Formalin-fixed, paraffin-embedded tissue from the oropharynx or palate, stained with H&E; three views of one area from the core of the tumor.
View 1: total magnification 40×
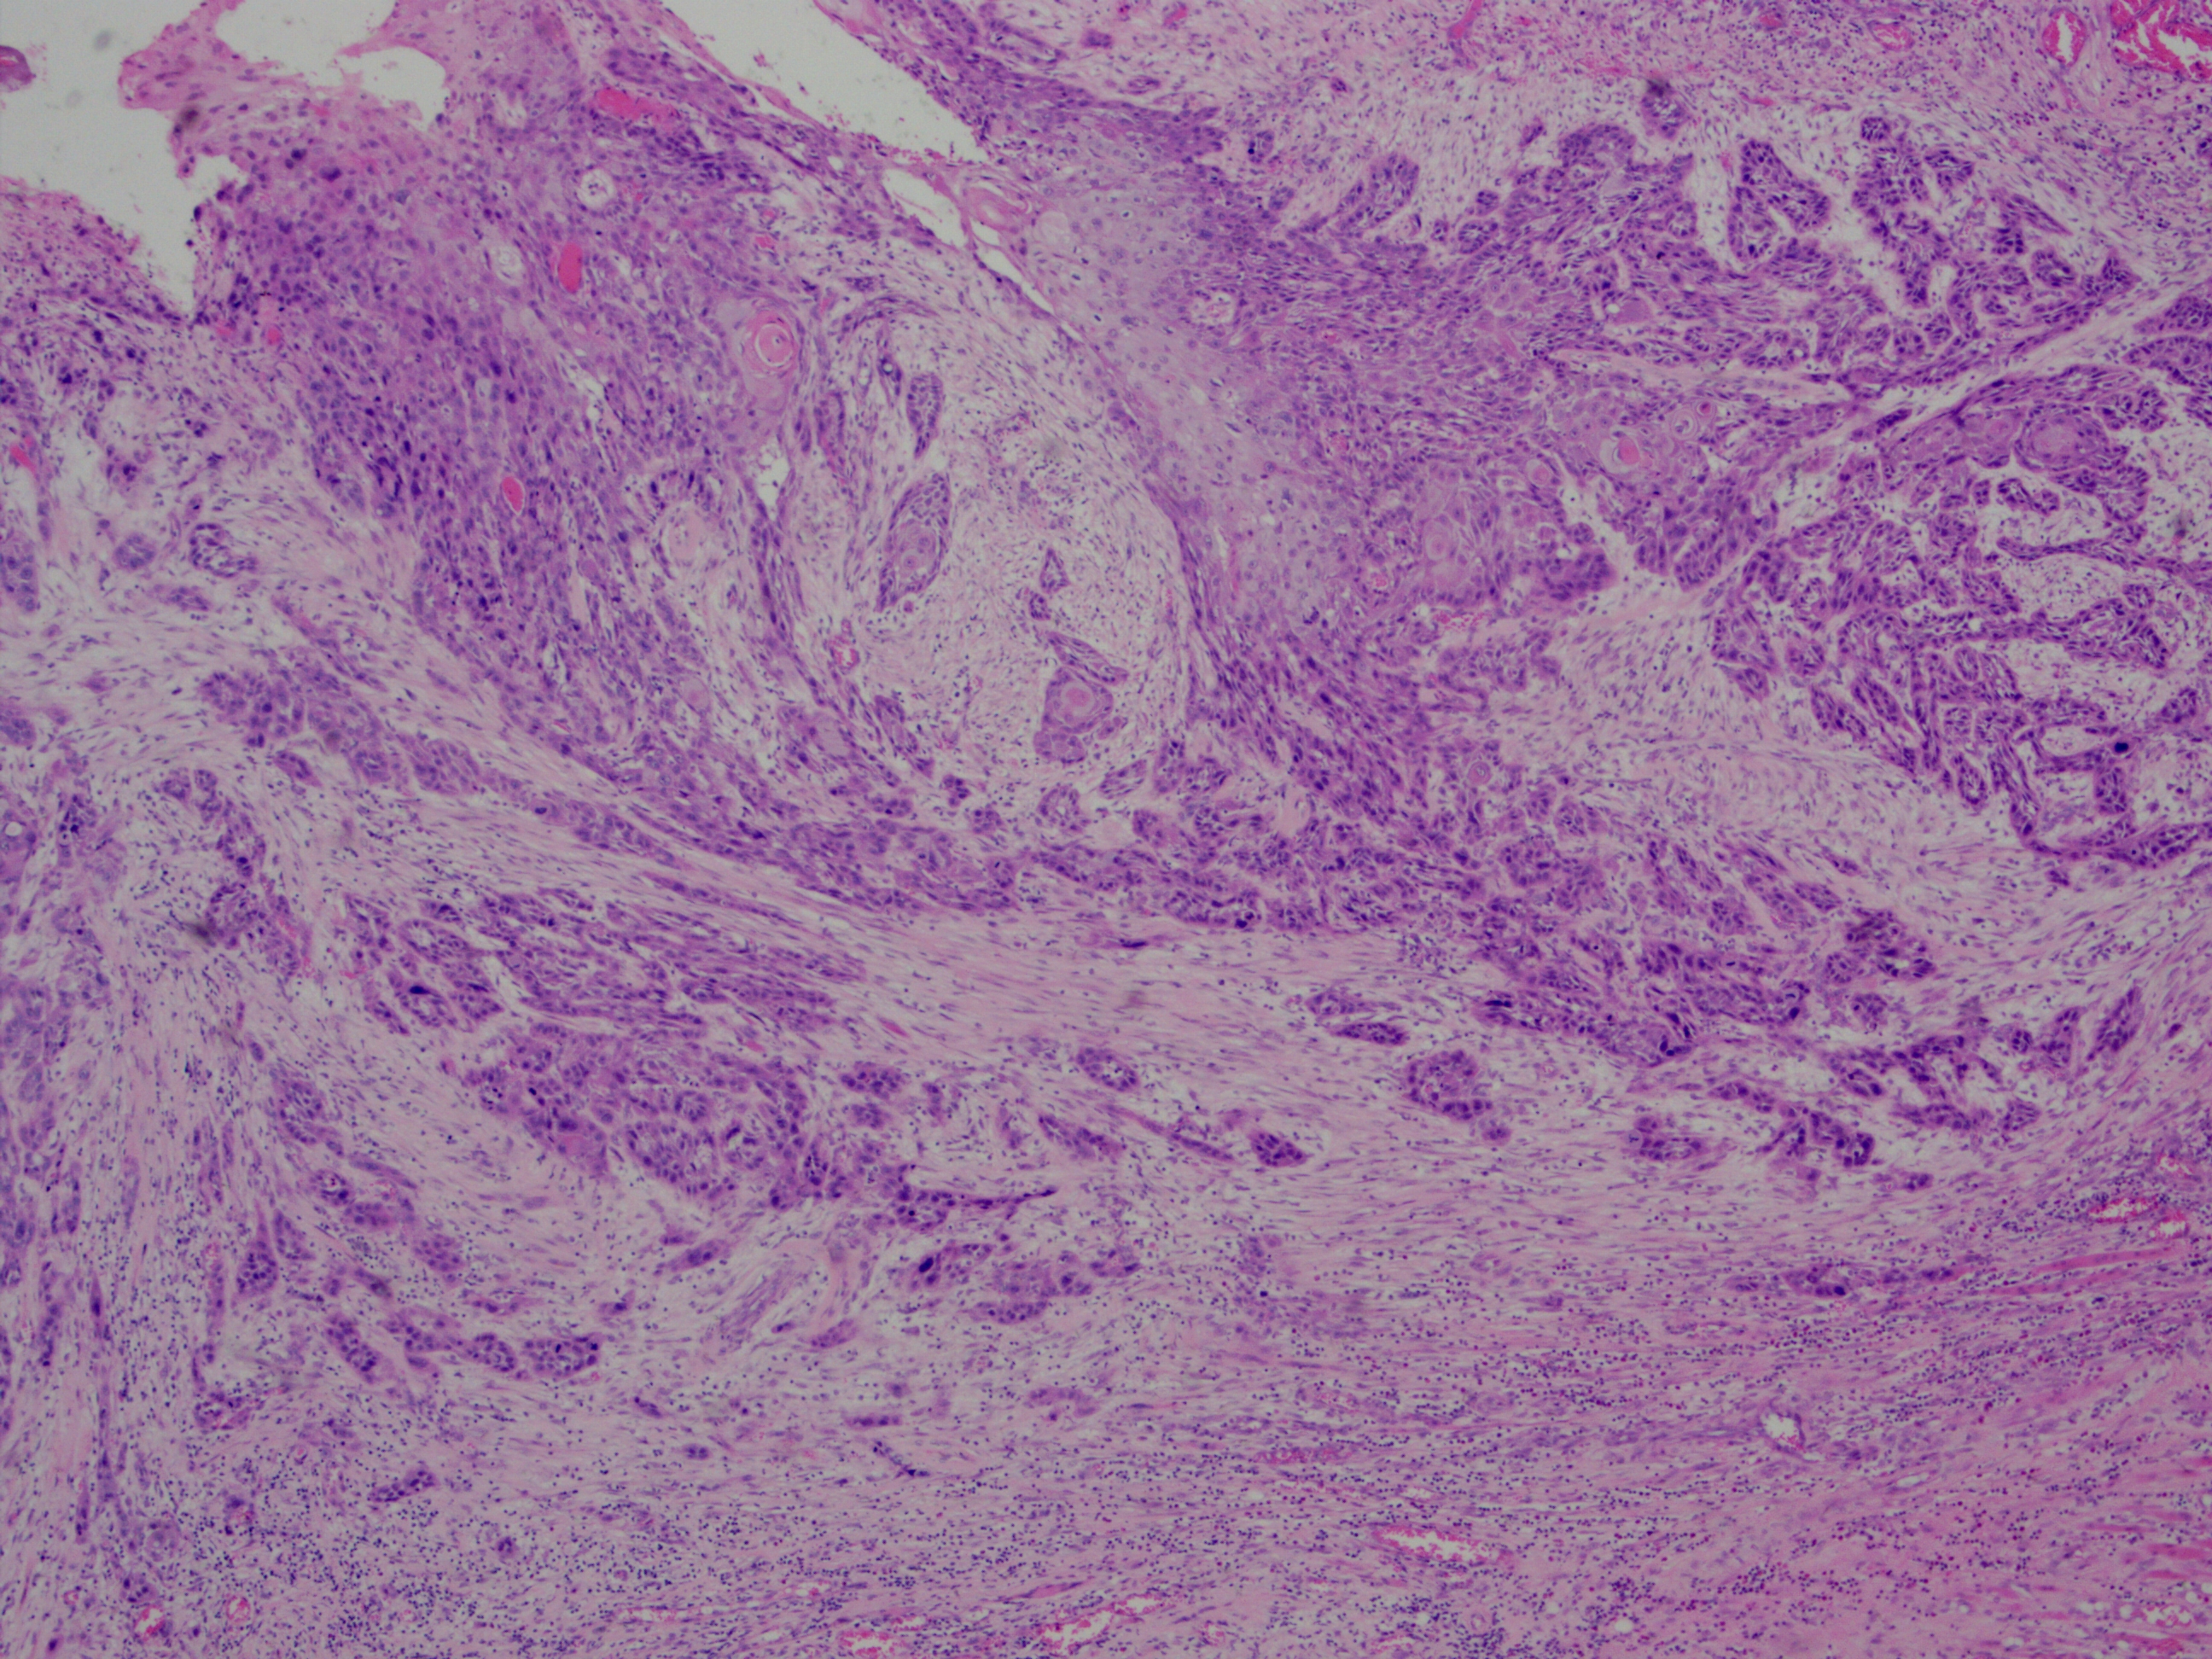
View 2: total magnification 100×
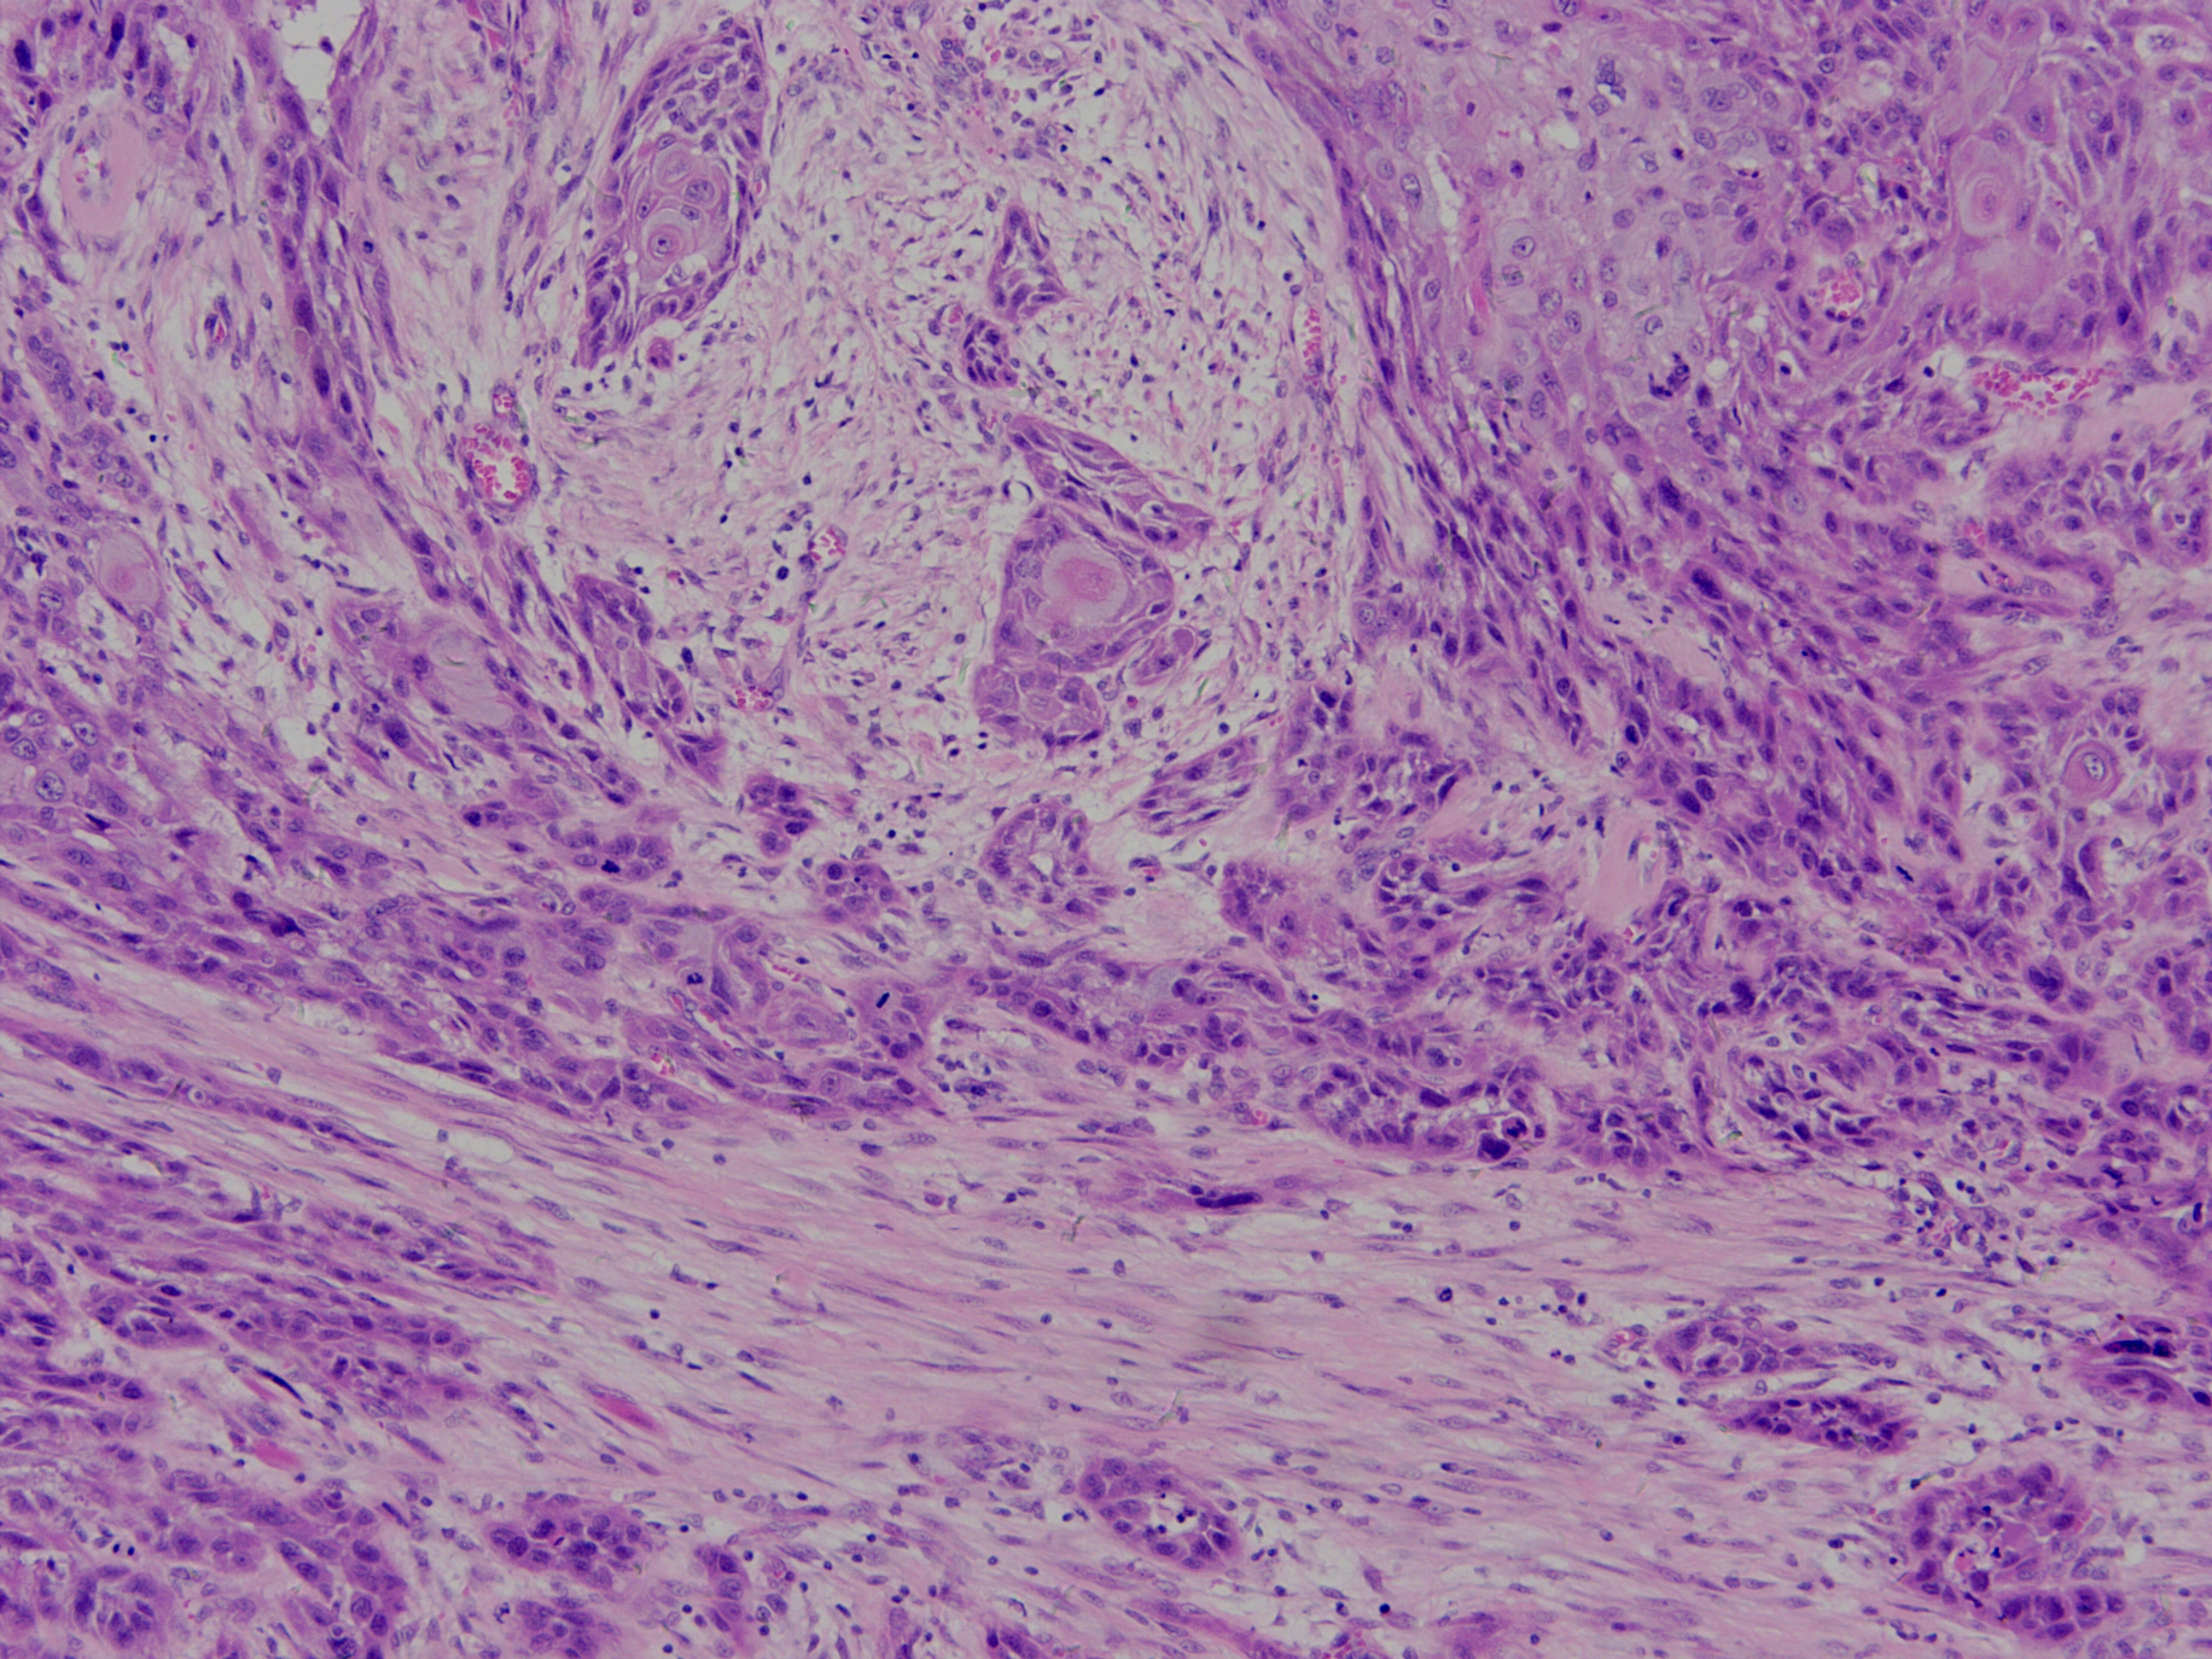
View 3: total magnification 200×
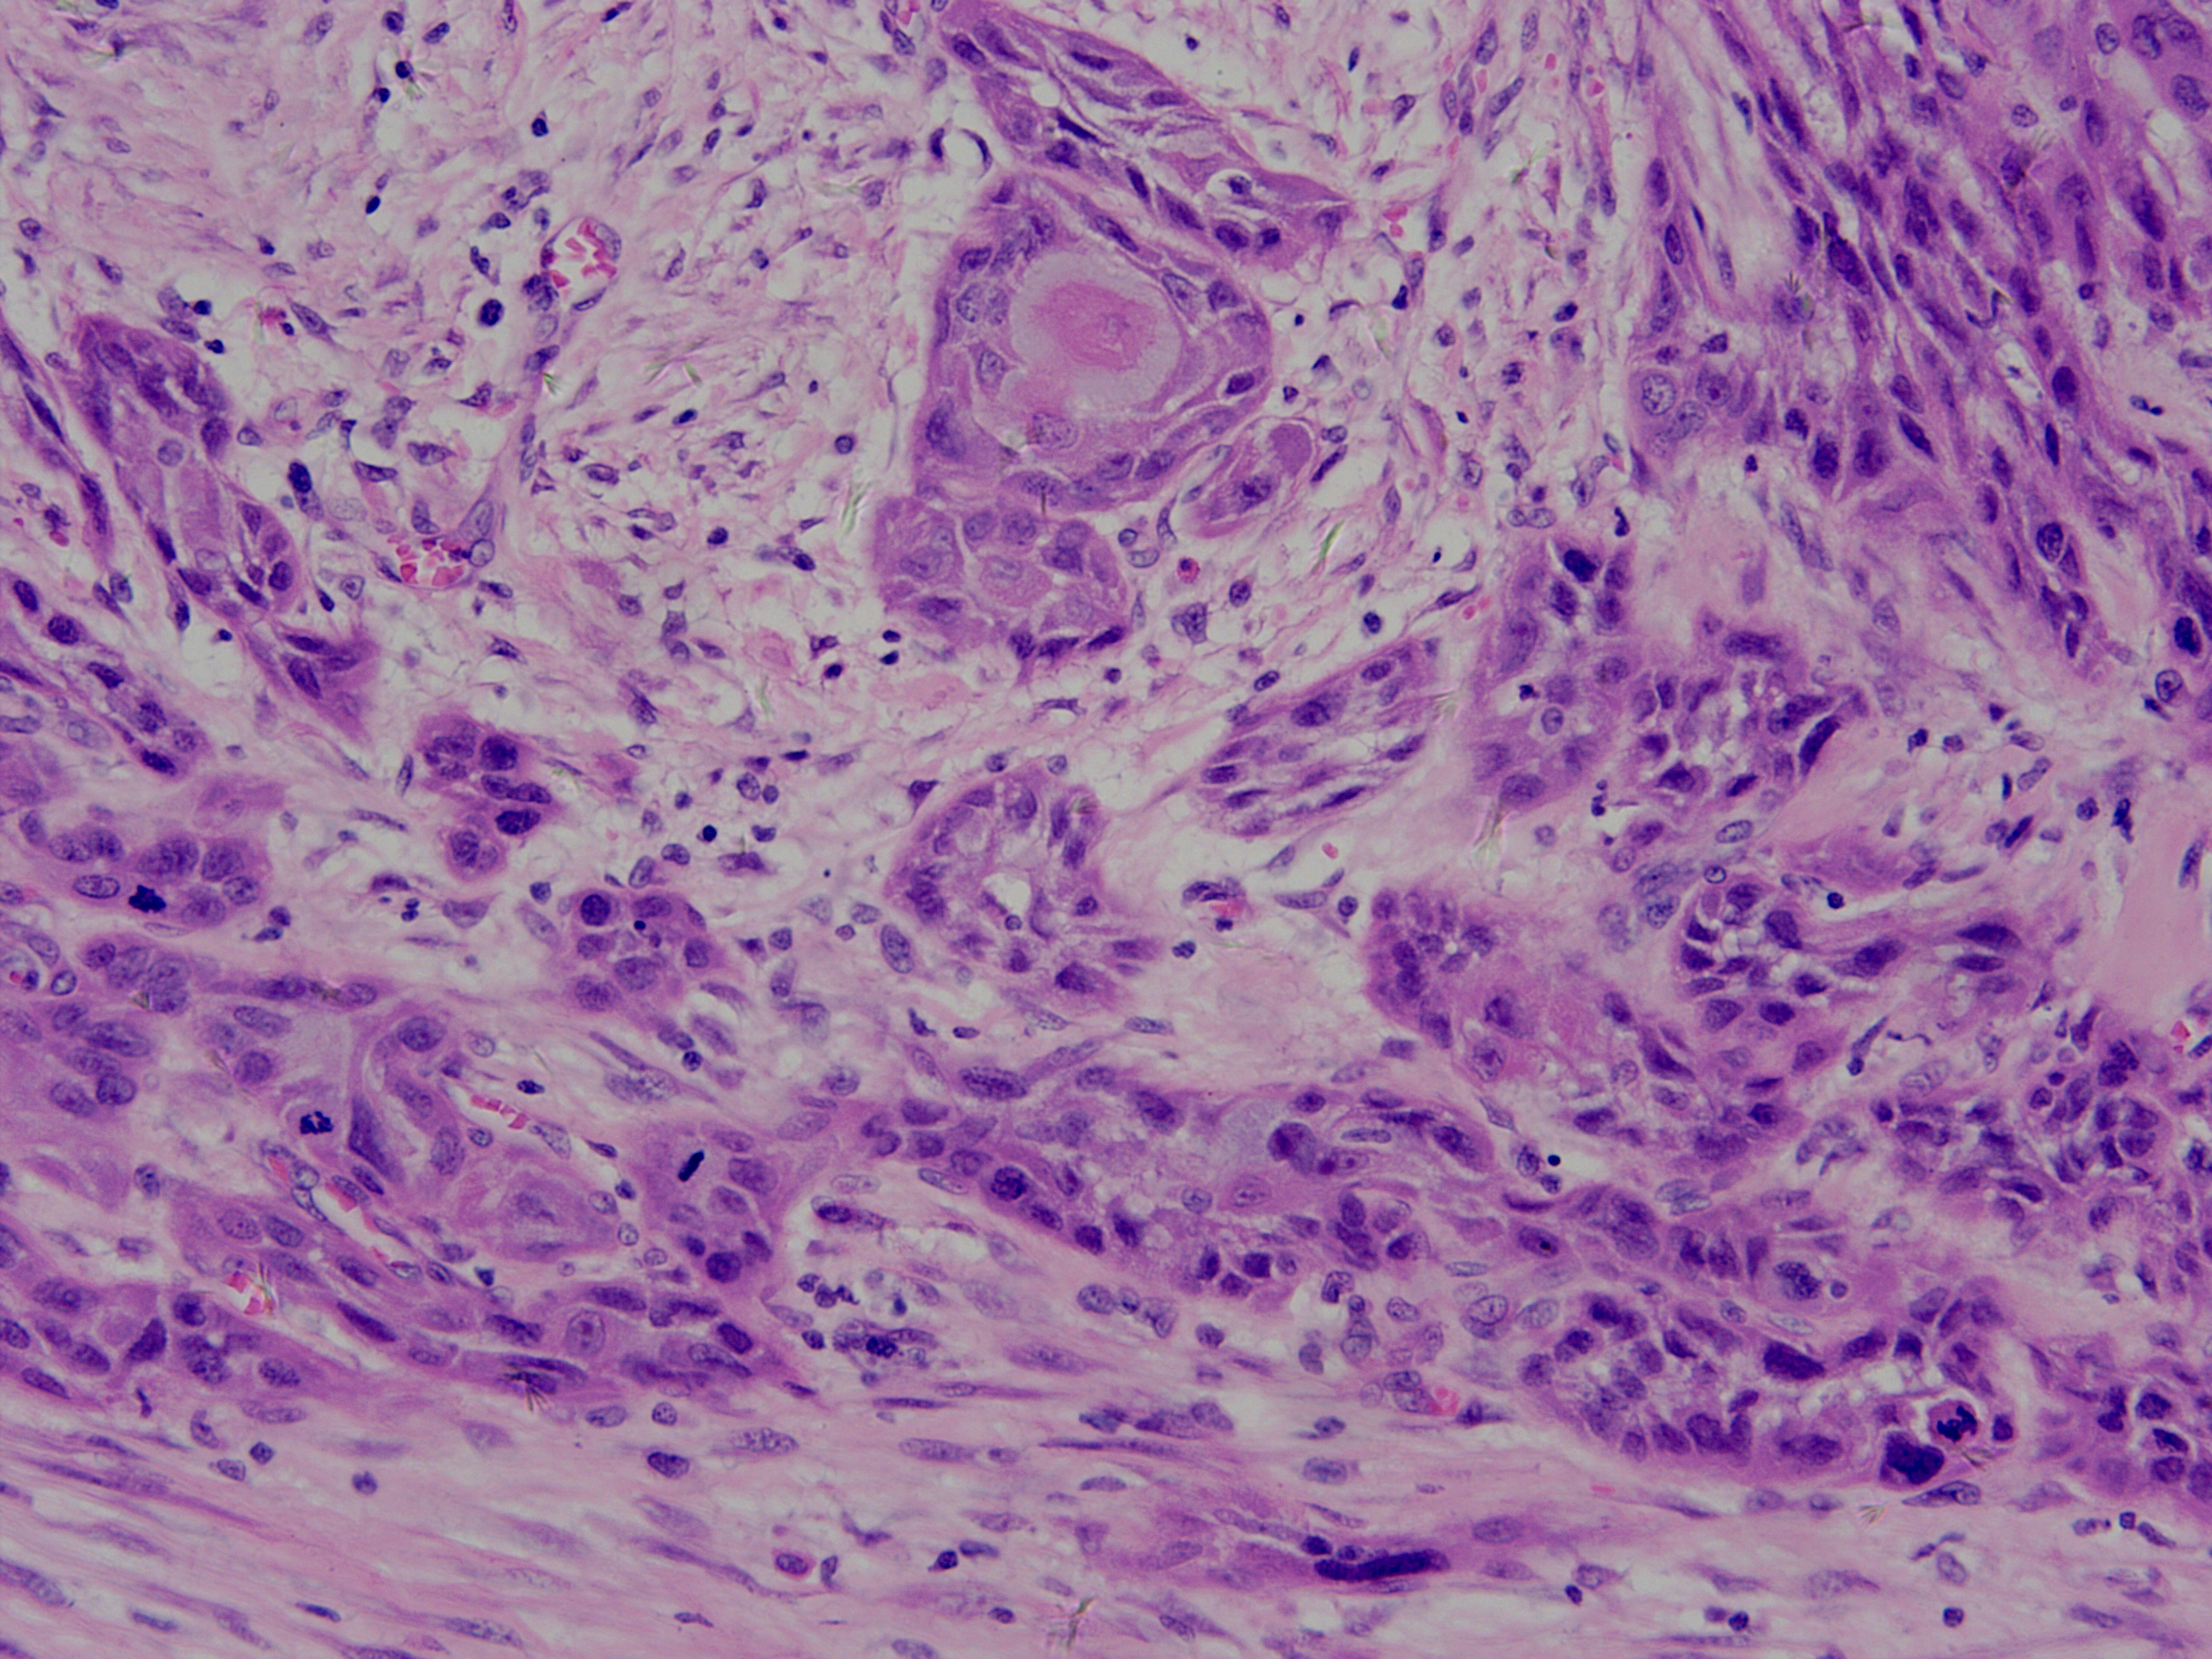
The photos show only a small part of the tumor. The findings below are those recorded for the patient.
The diagnosis is well differentiated squamous cell carcinoma of the oropharynx or palate. The record notes metastasis to head and neck lymph nodes. There is no record of perineural invasion or vascular invasion. The record gives the resection margin as involved by tumor.